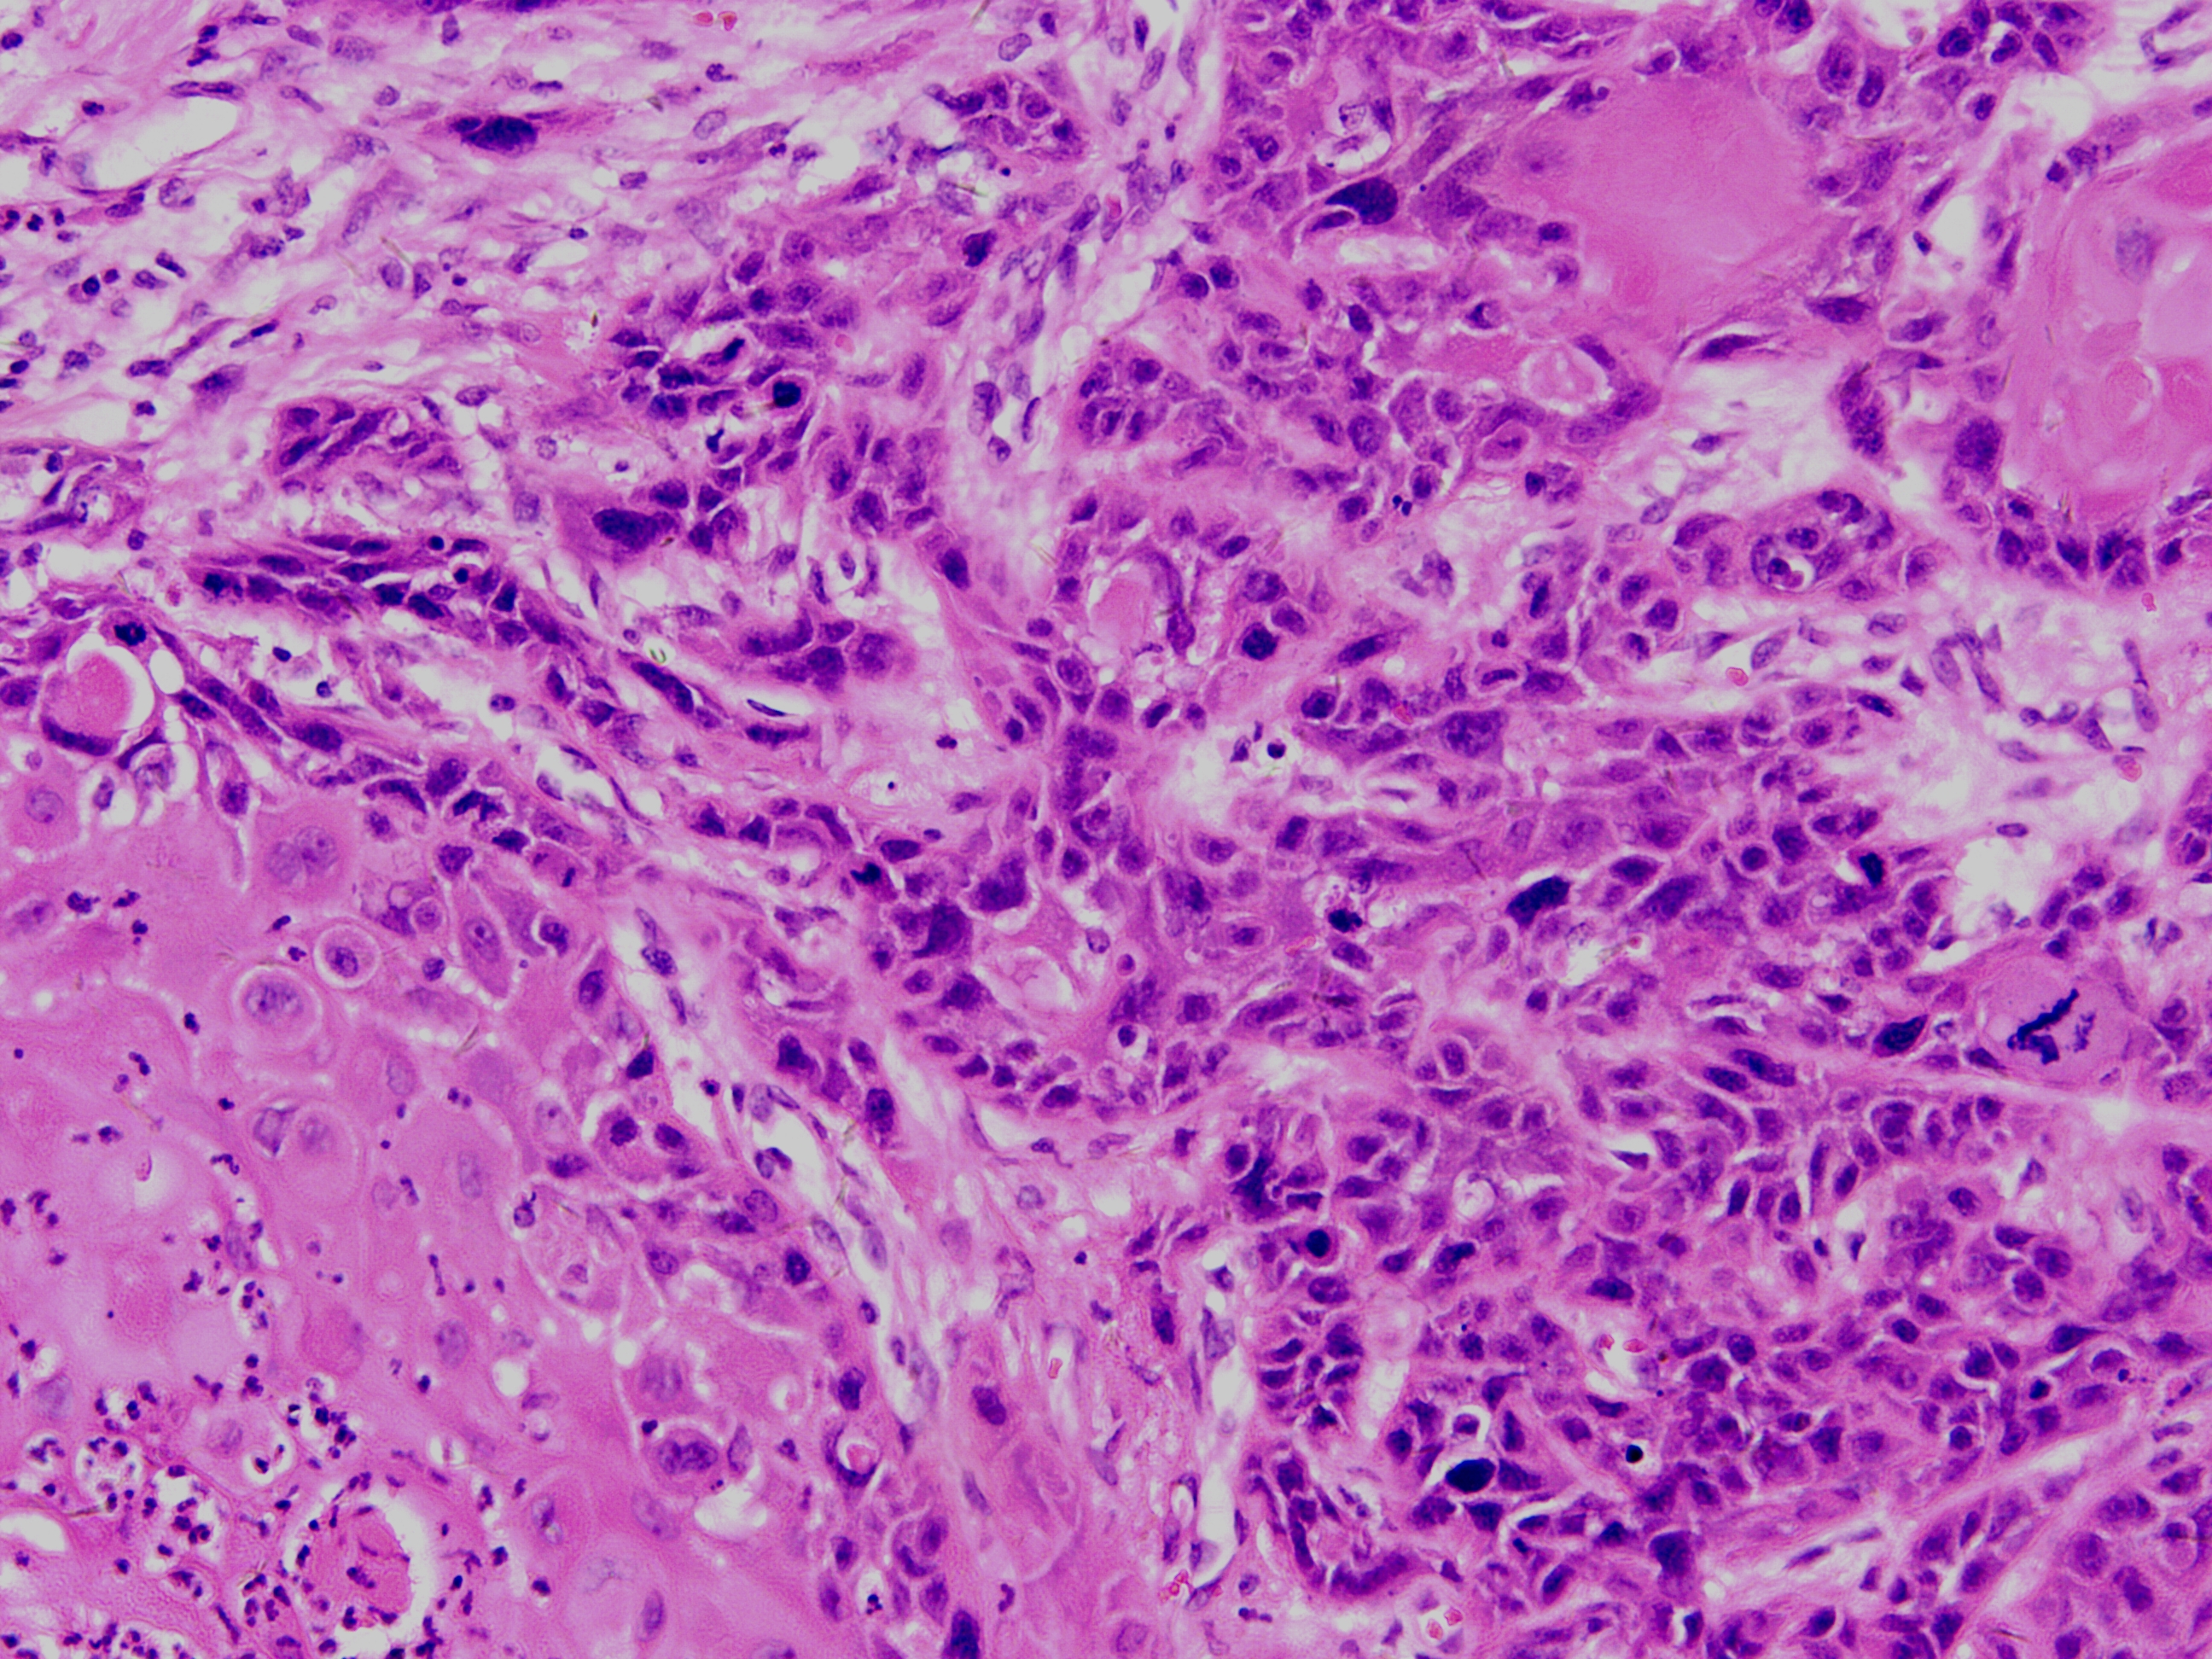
Figure 1. H&E, original magnification ×200.
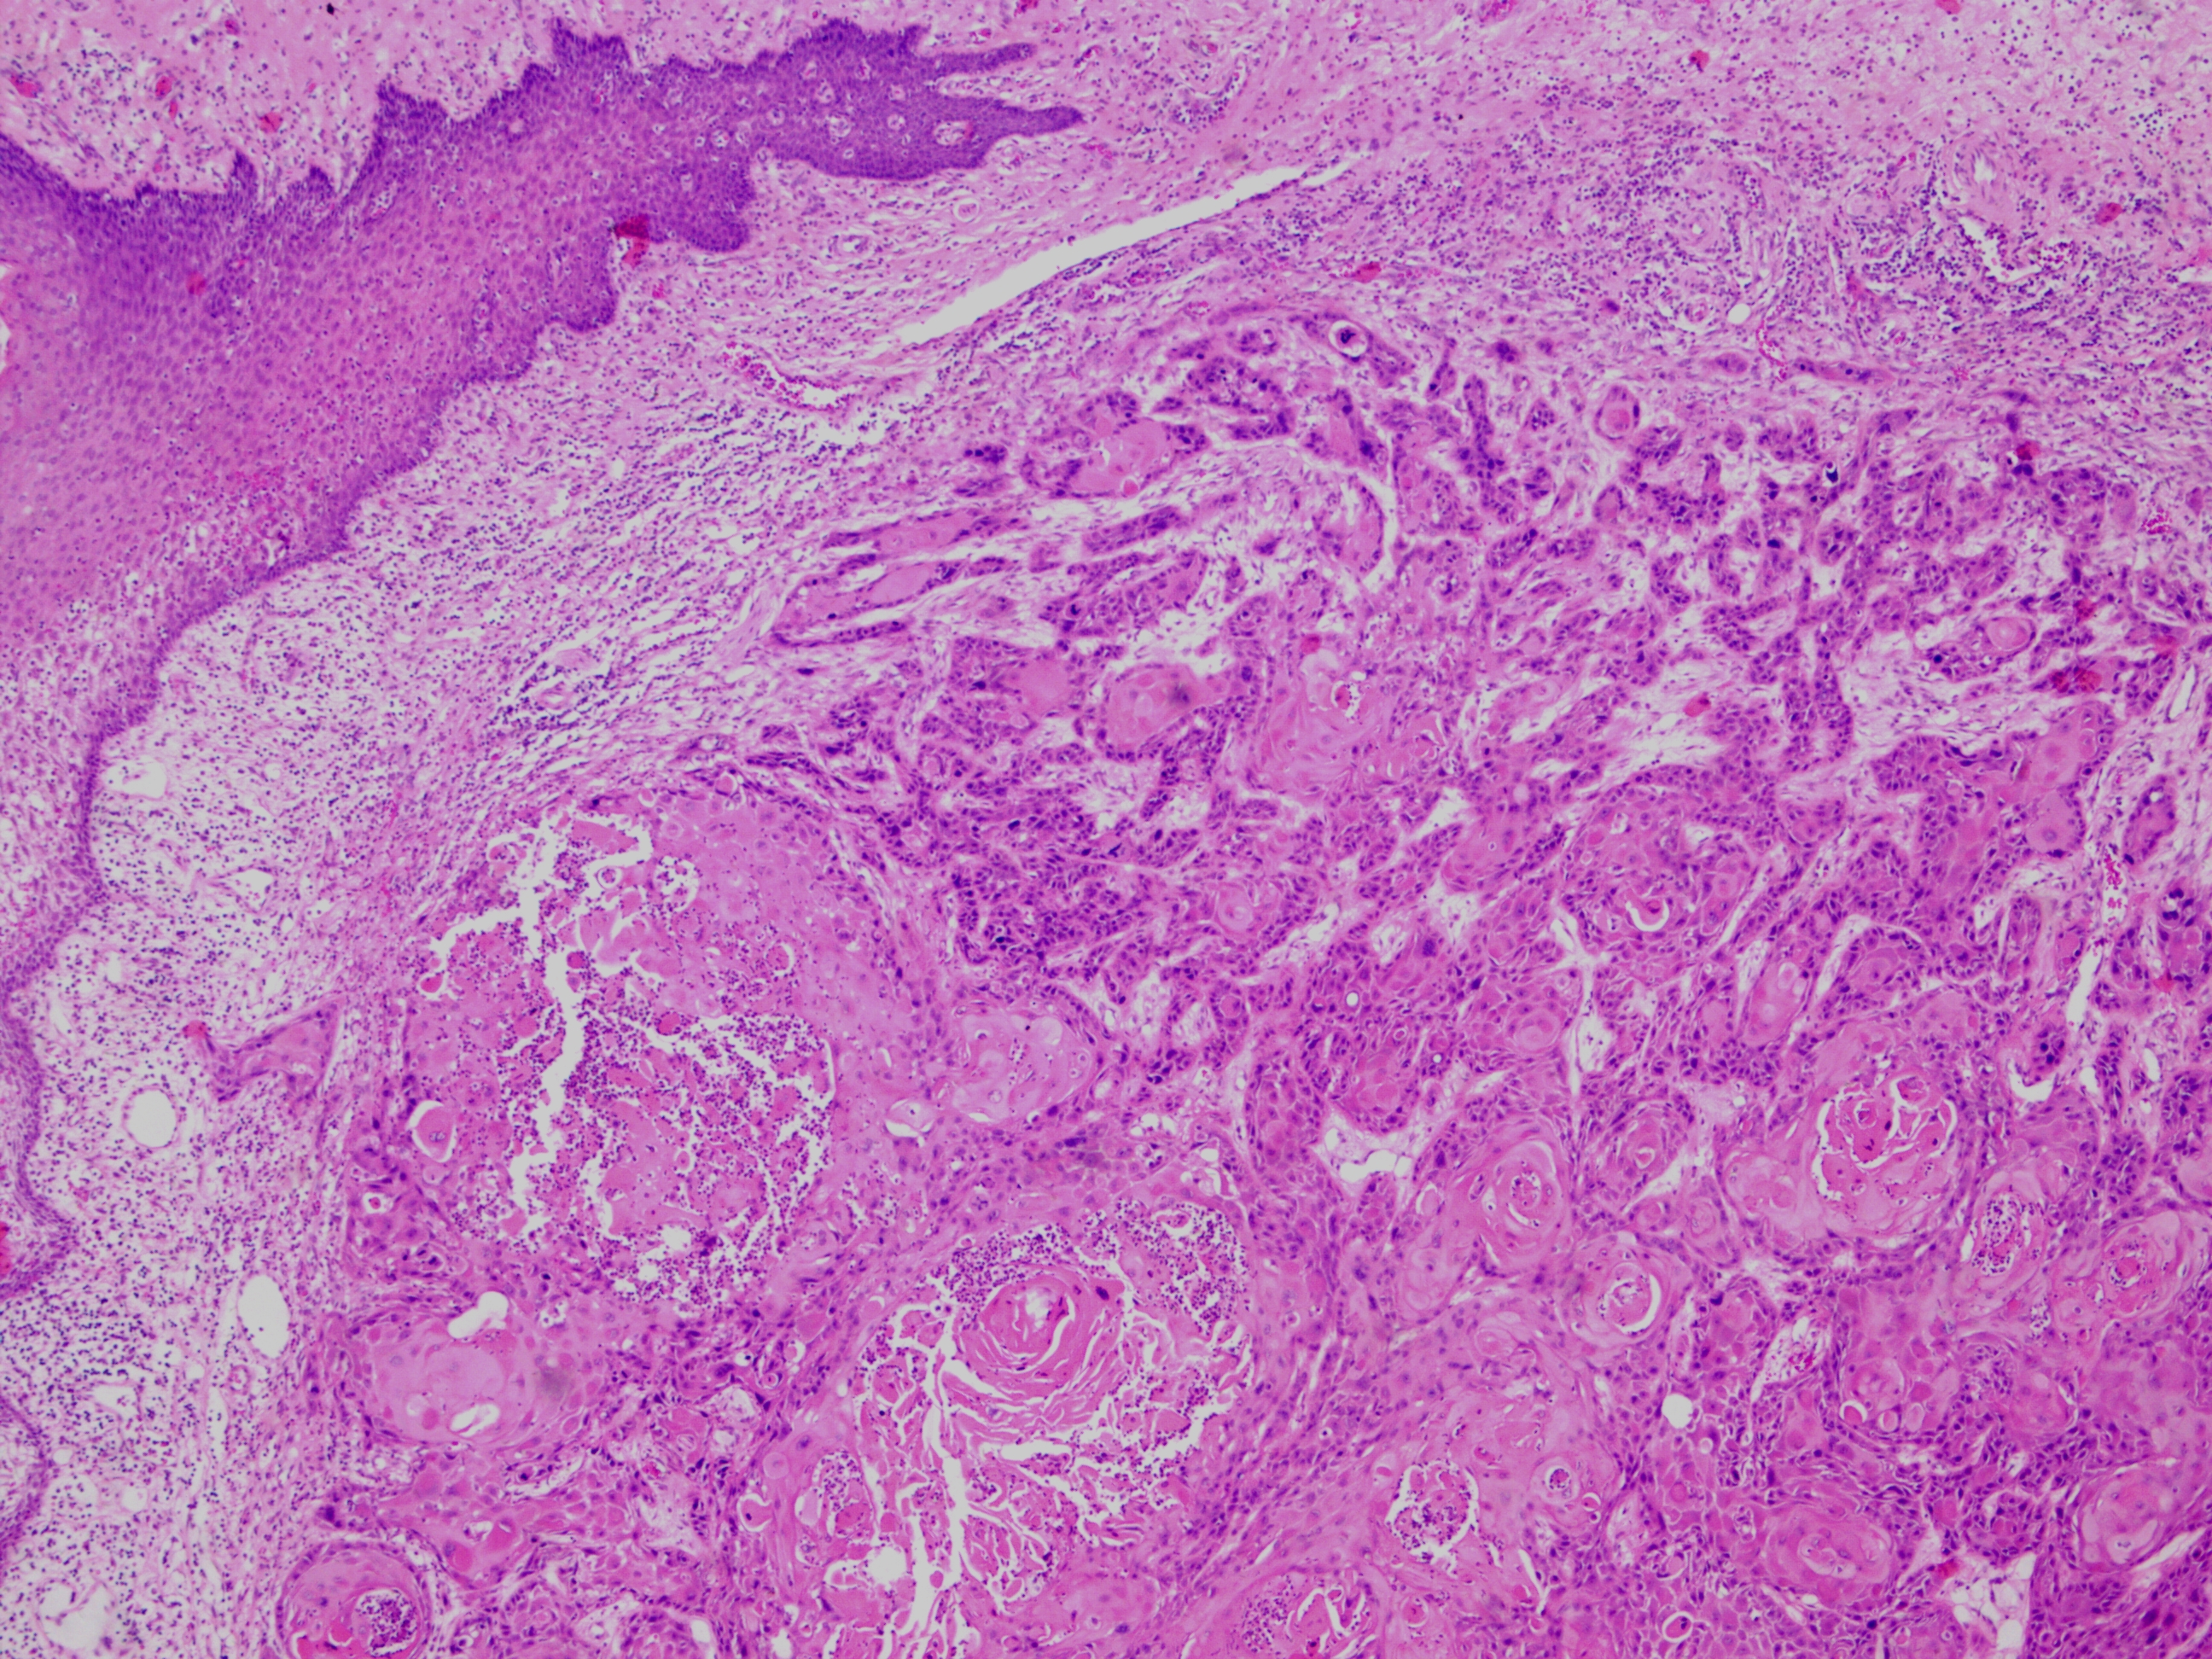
Figure 2. H&E, original magnification ×40.
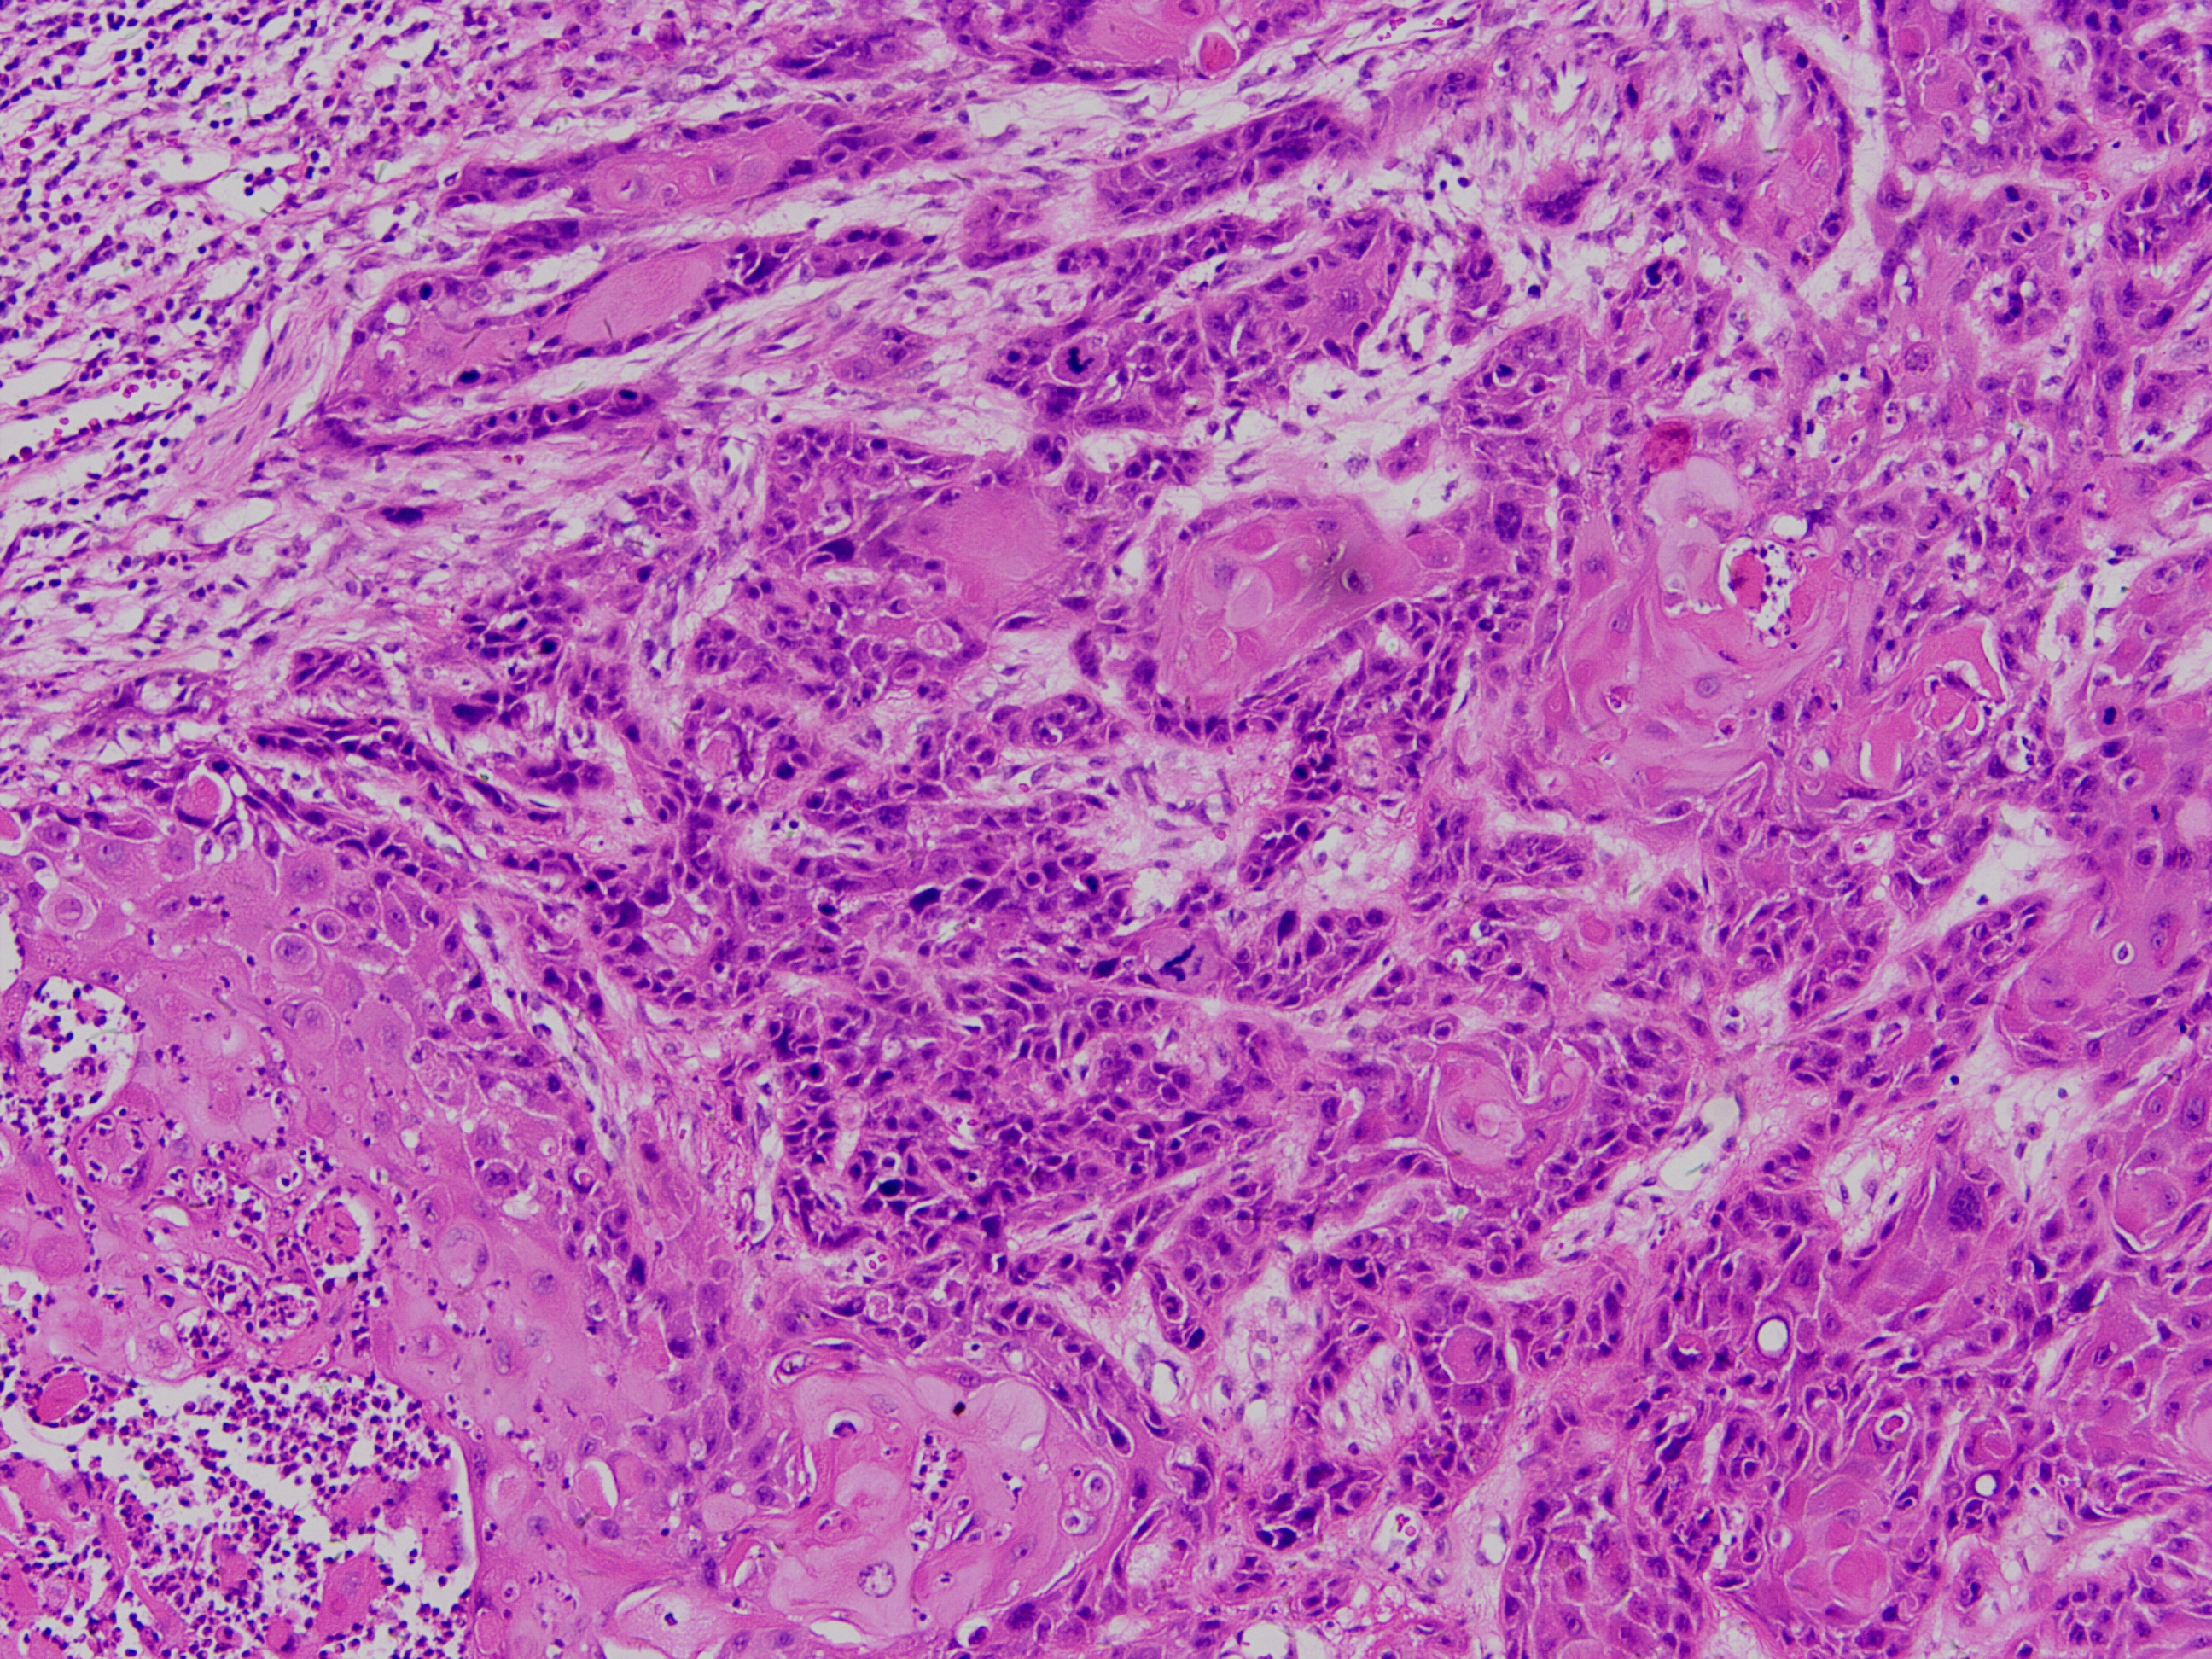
Figure 3. H&E, original magnification ×100.
Light microscopy, hematoxylin and eosin stain, tissue from the tongue. In view is the lesion.
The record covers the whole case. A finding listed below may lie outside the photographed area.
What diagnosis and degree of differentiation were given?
Well differentiated oral squamous cell carcinoma.
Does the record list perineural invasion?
No, none was recorded.
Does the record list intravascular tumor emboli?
No, none was recorded.
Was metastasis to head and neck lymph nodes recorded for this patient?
No.
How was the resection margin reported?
Clear of tumor.